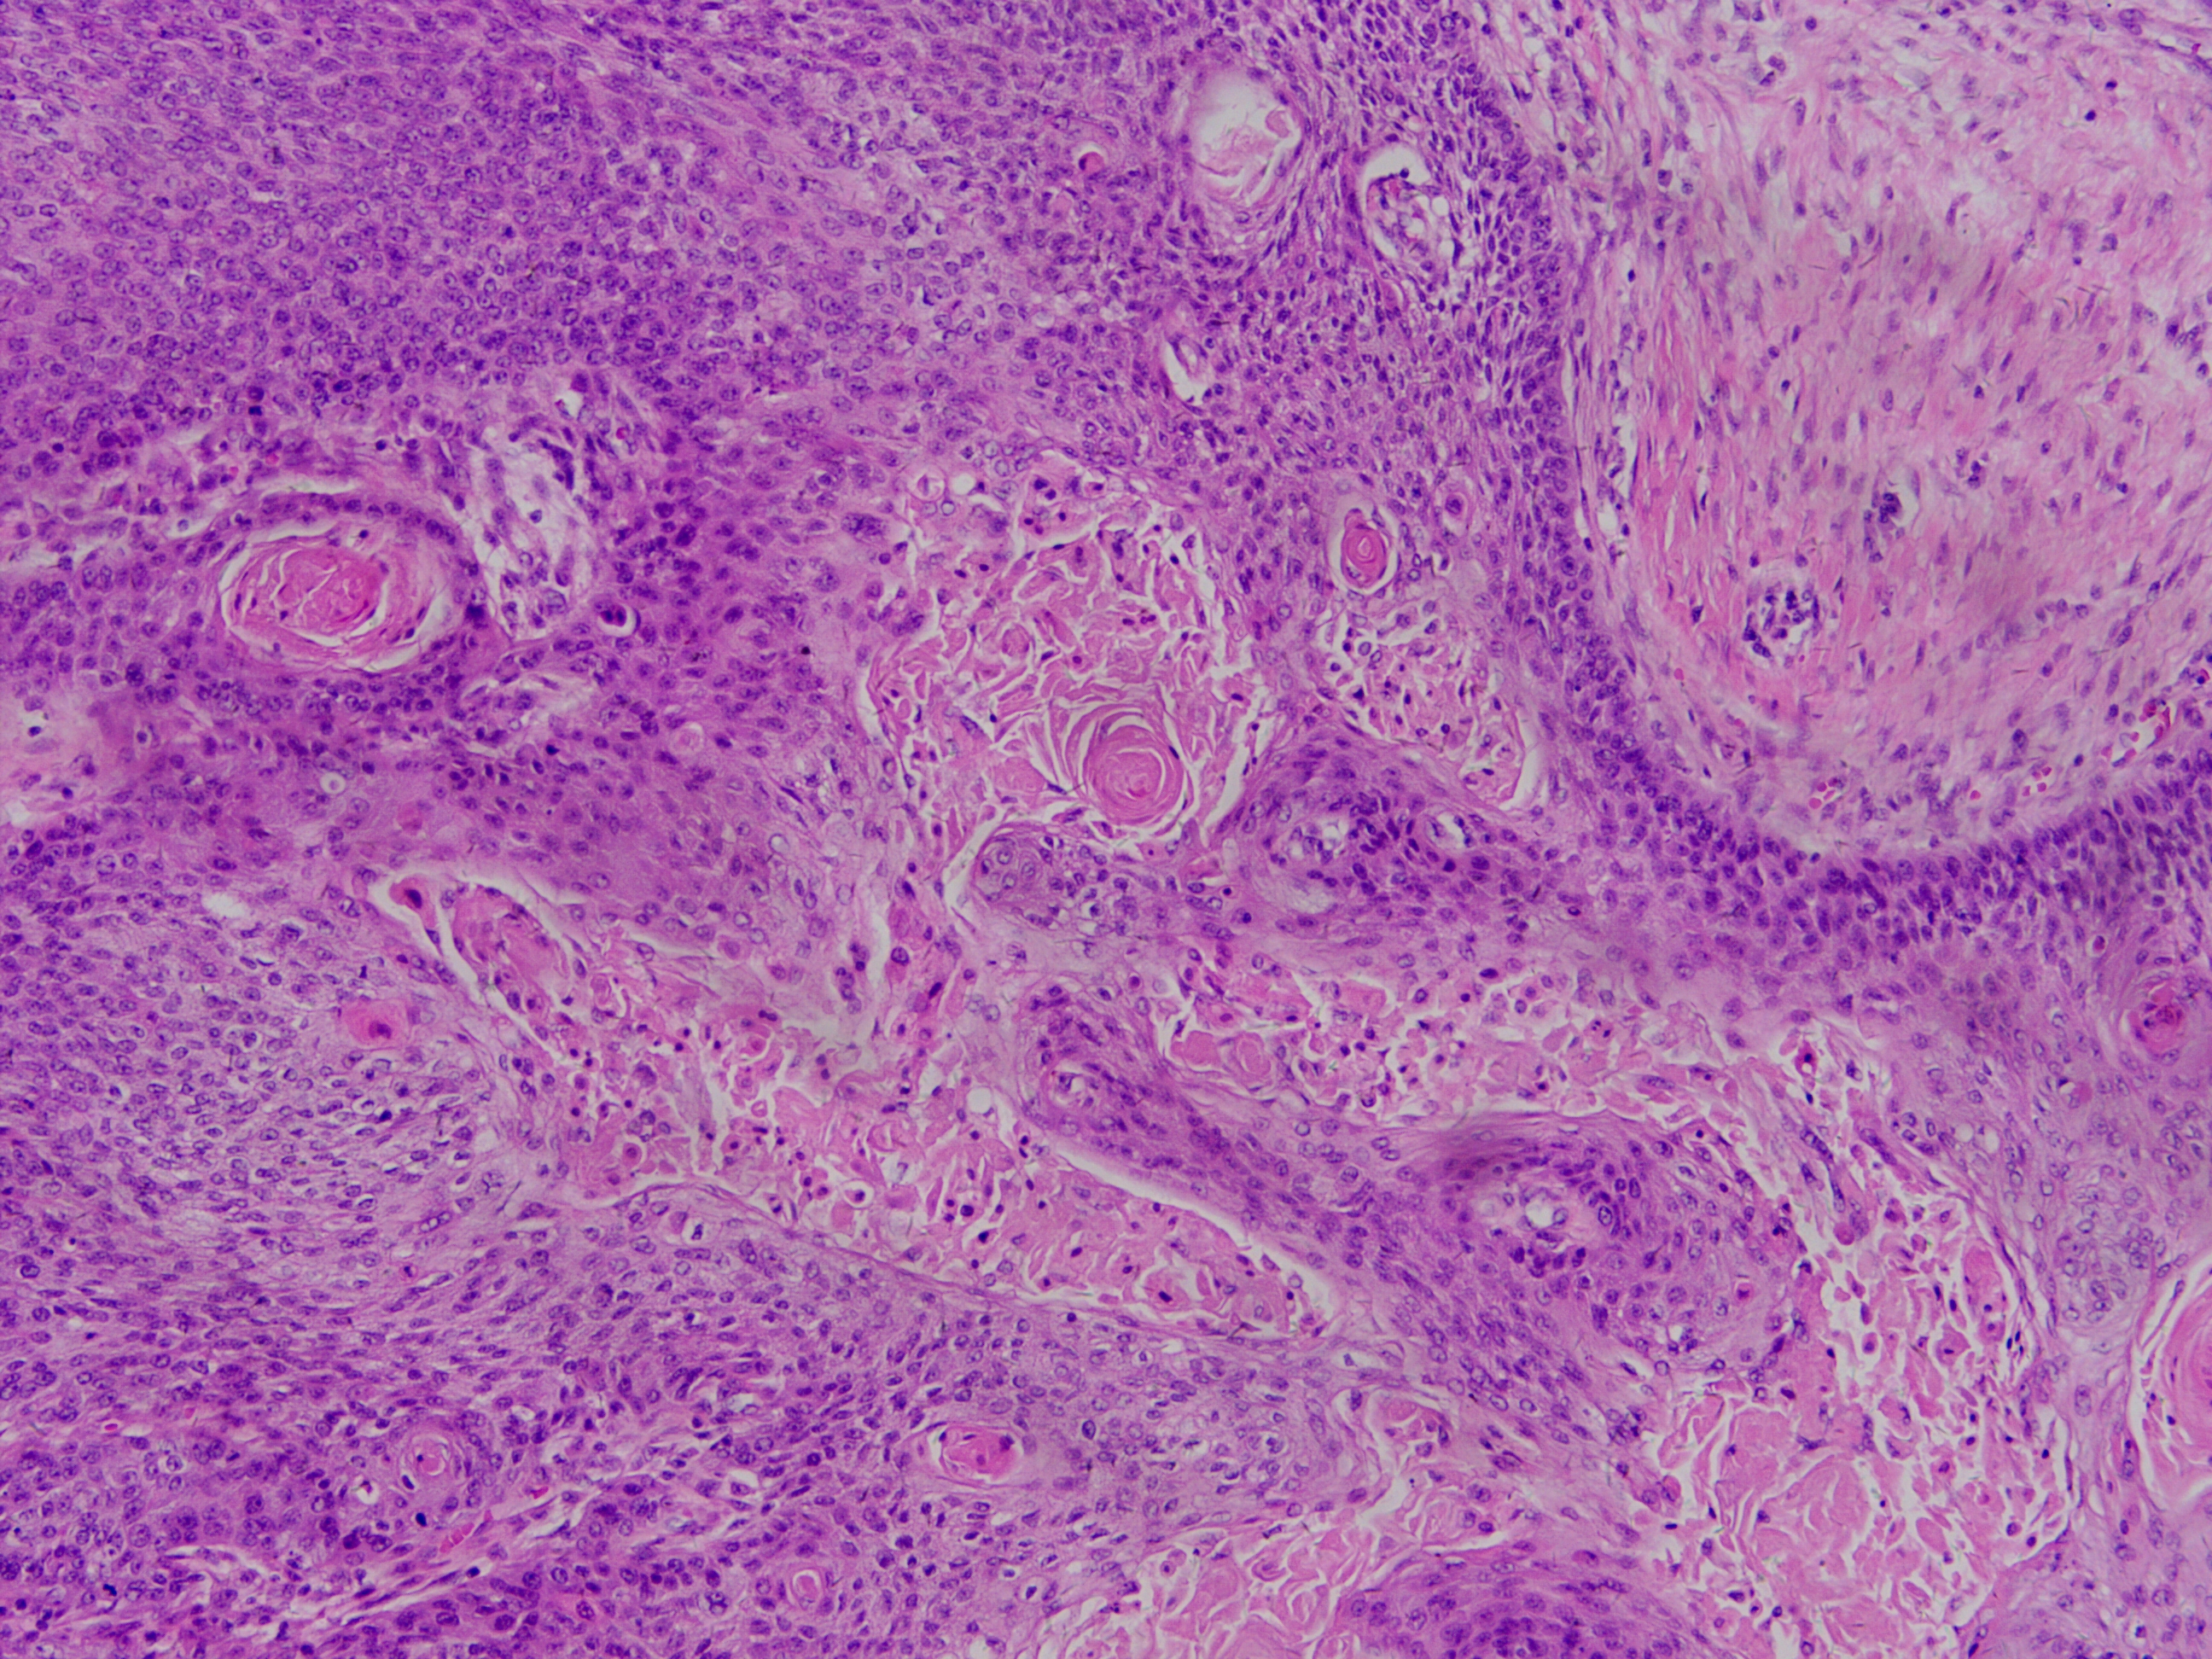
Figure 1. H&E, ×100.
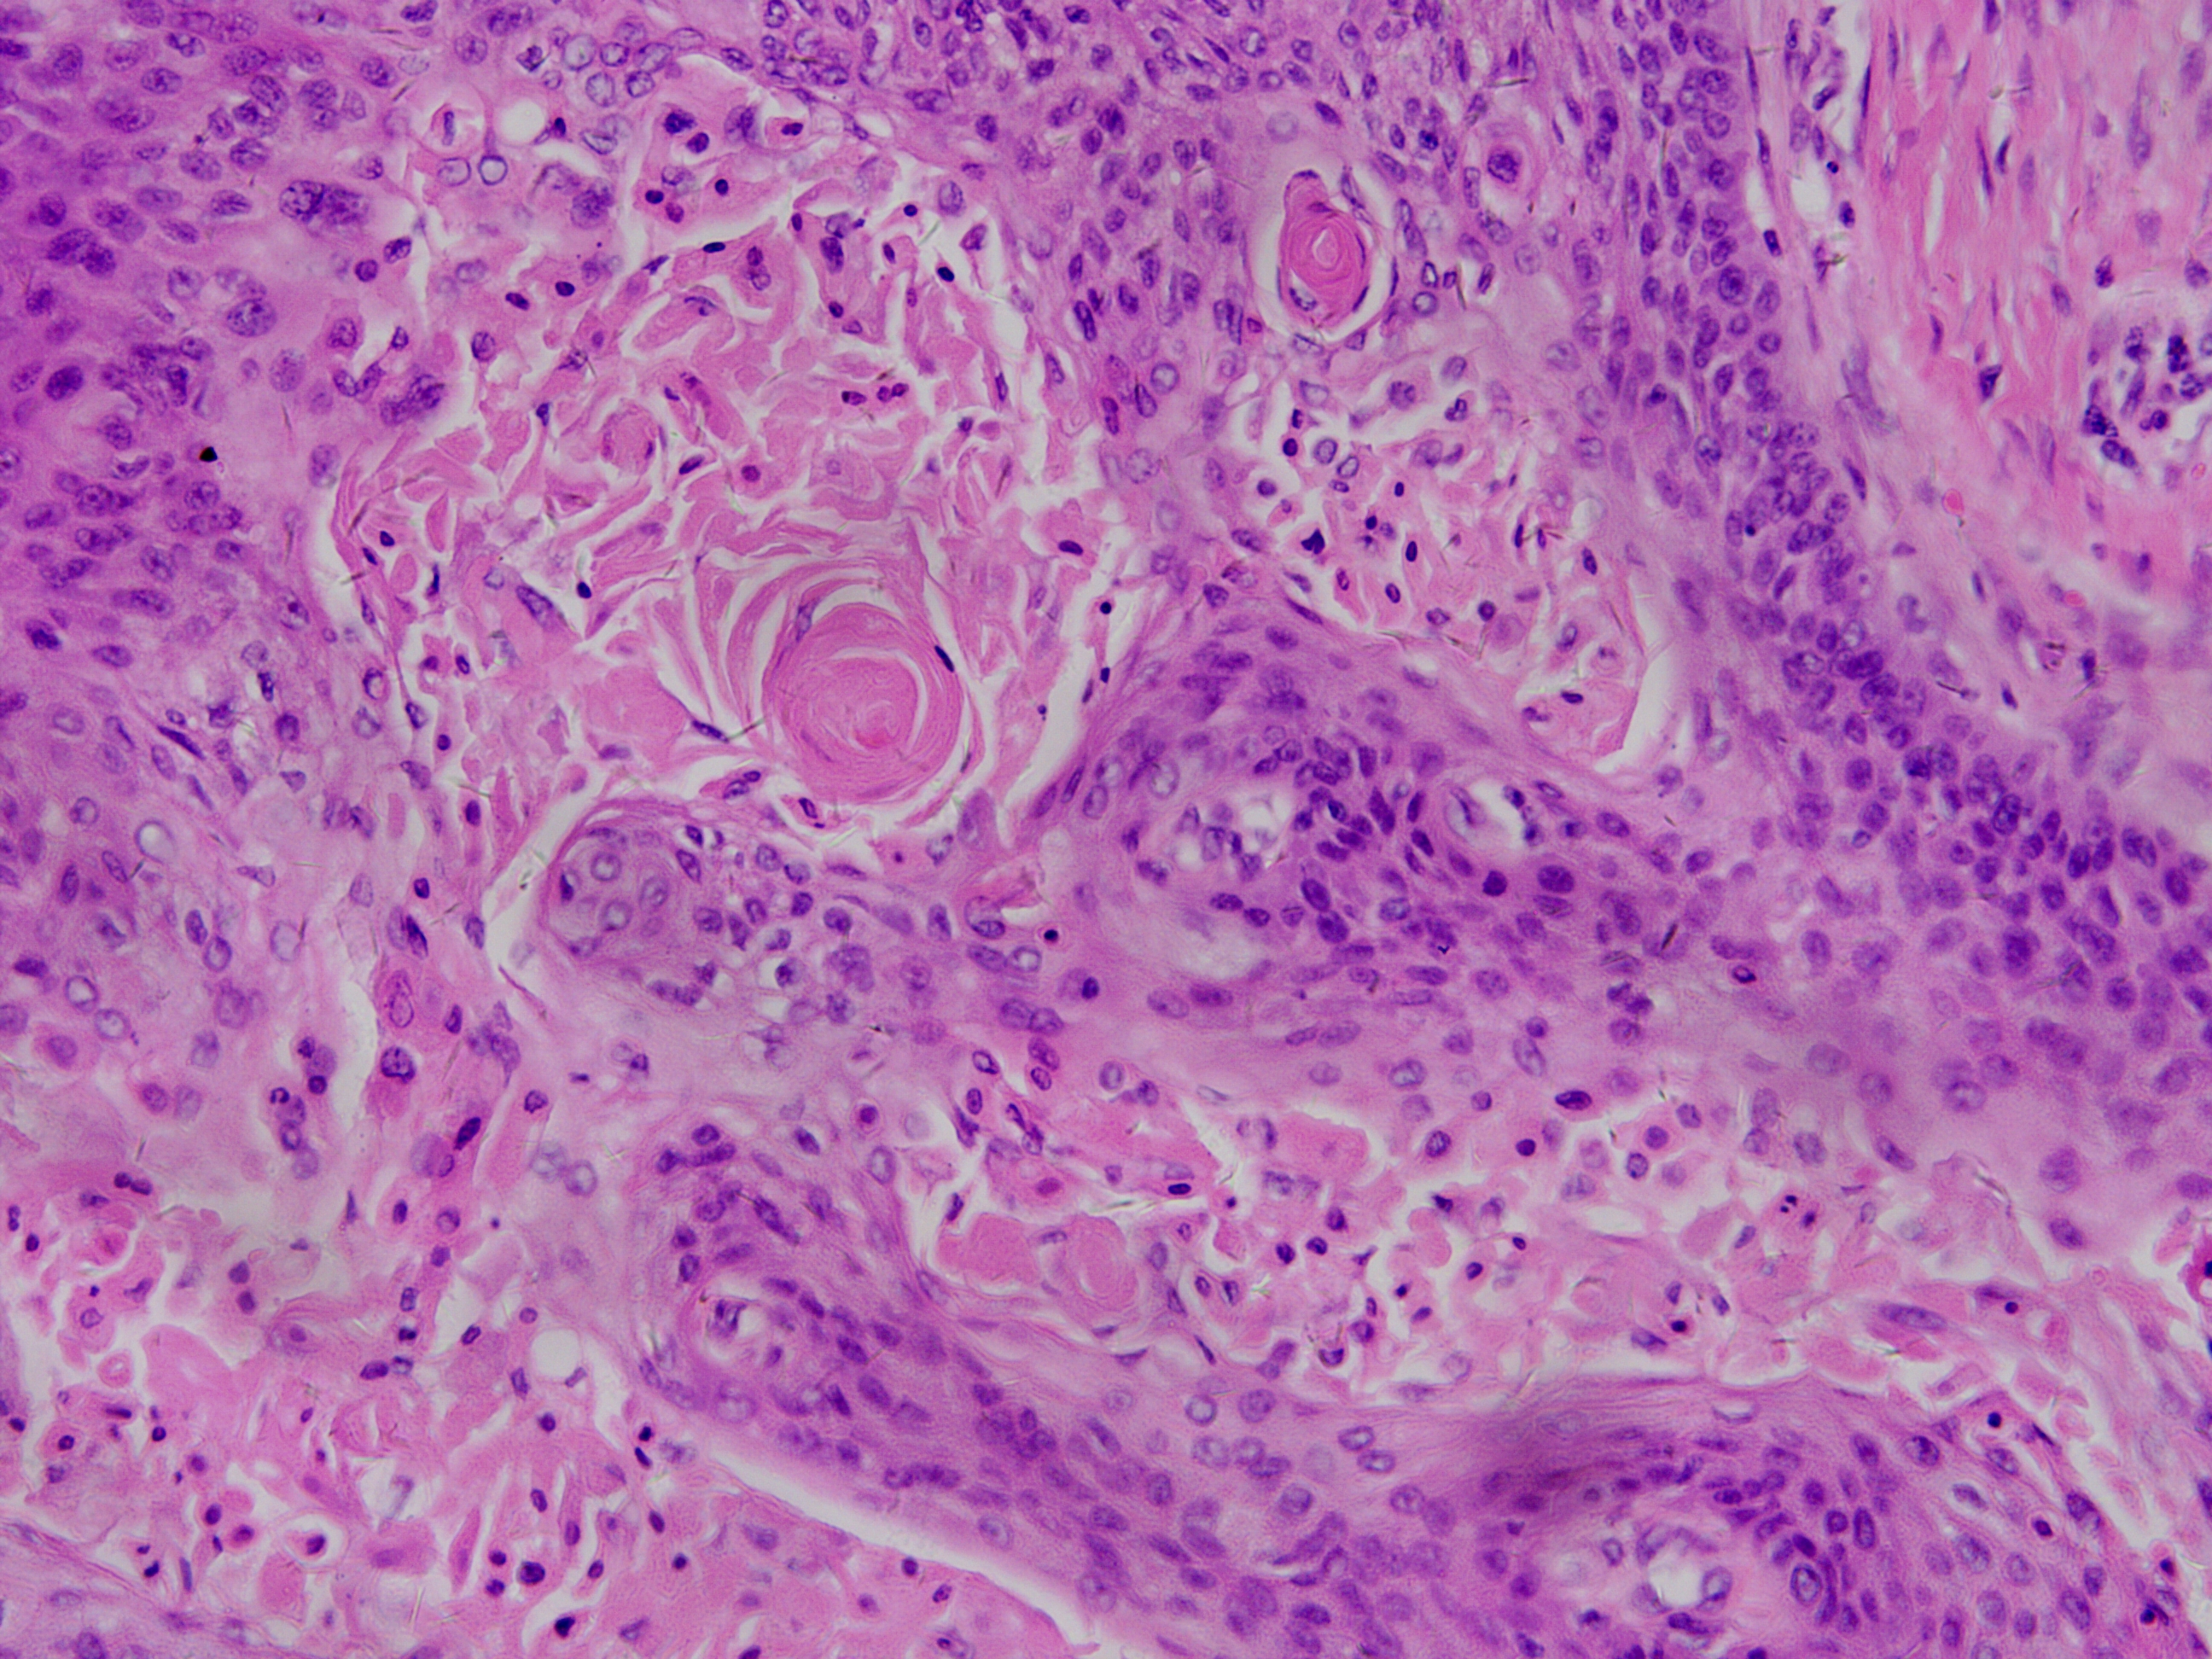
Figure 2. H&E, ×200.
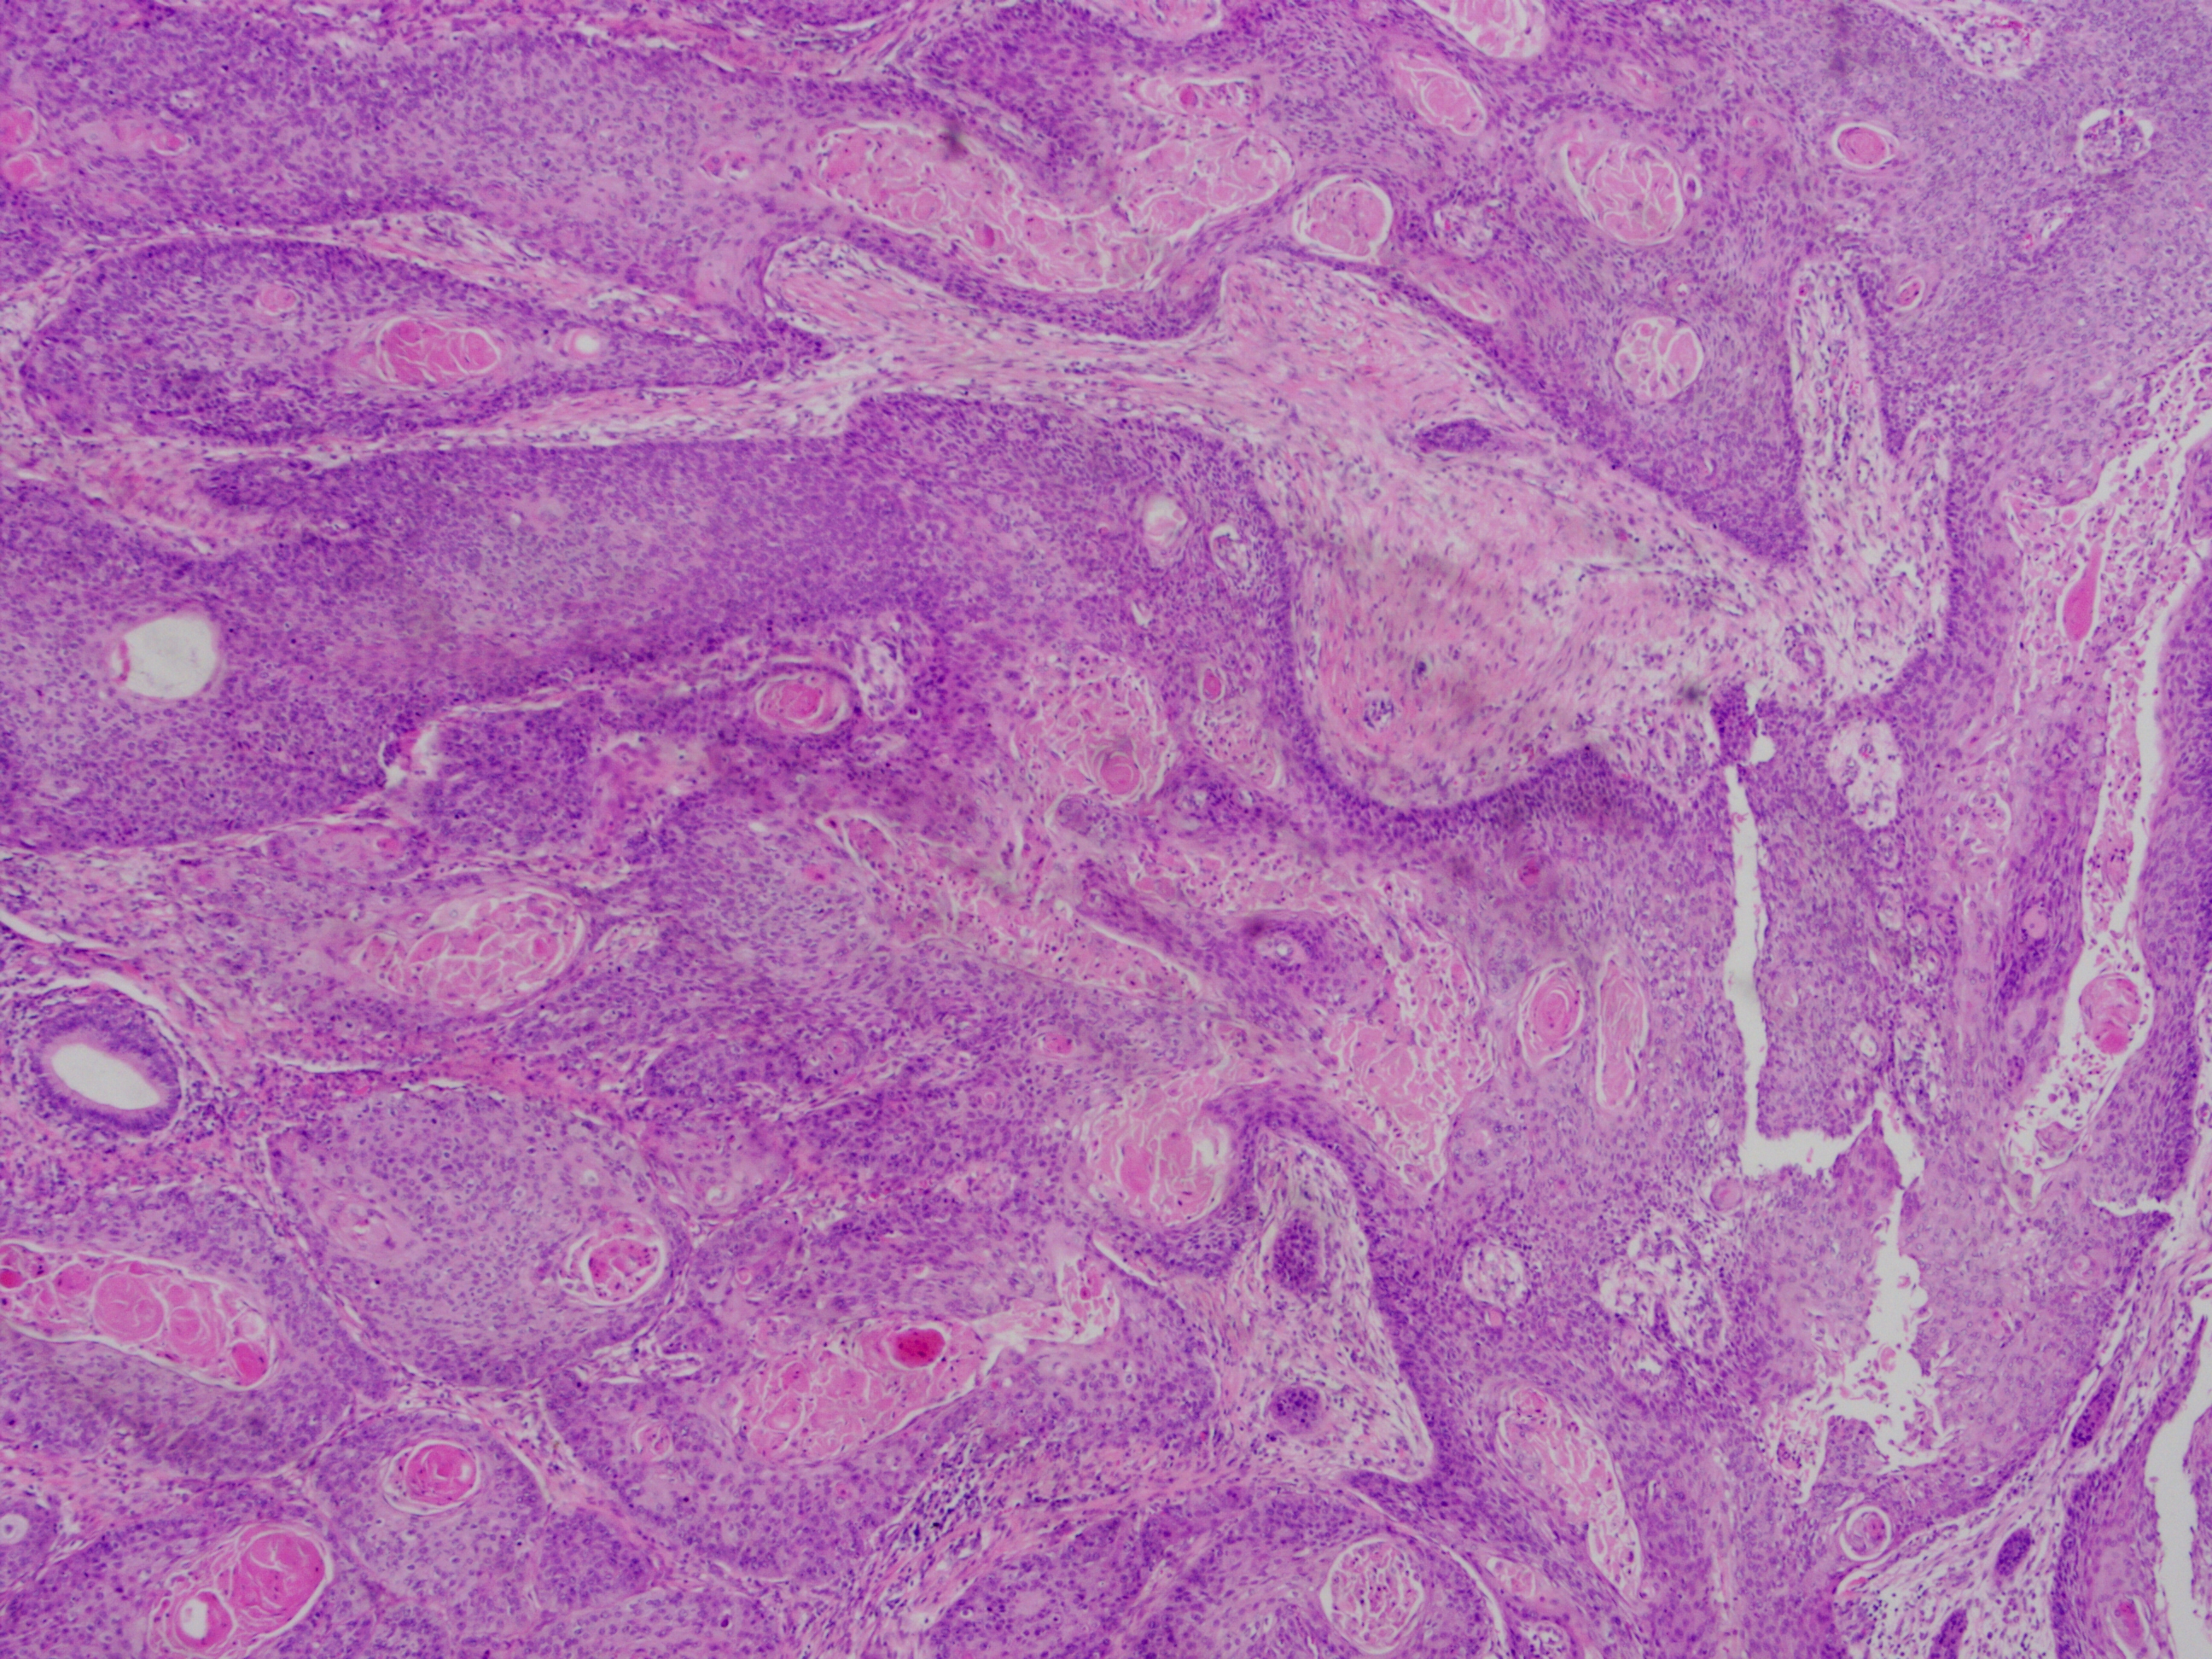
Figure 3. H&E, ×40.
Light microscopy, hematoxylin and eosin stain, tissue from the tongue. In view is the central part of the tumor.
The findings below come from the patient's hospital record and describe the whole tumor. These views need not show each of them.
Diagnosis: squamous cell carcinoma
Histologic grade: moderately differentiated
Perineural invasion: not recorded
Vascular invasion: not recorded
Metastasis to head and neck lymph nodes: present
Surgical margin: negative